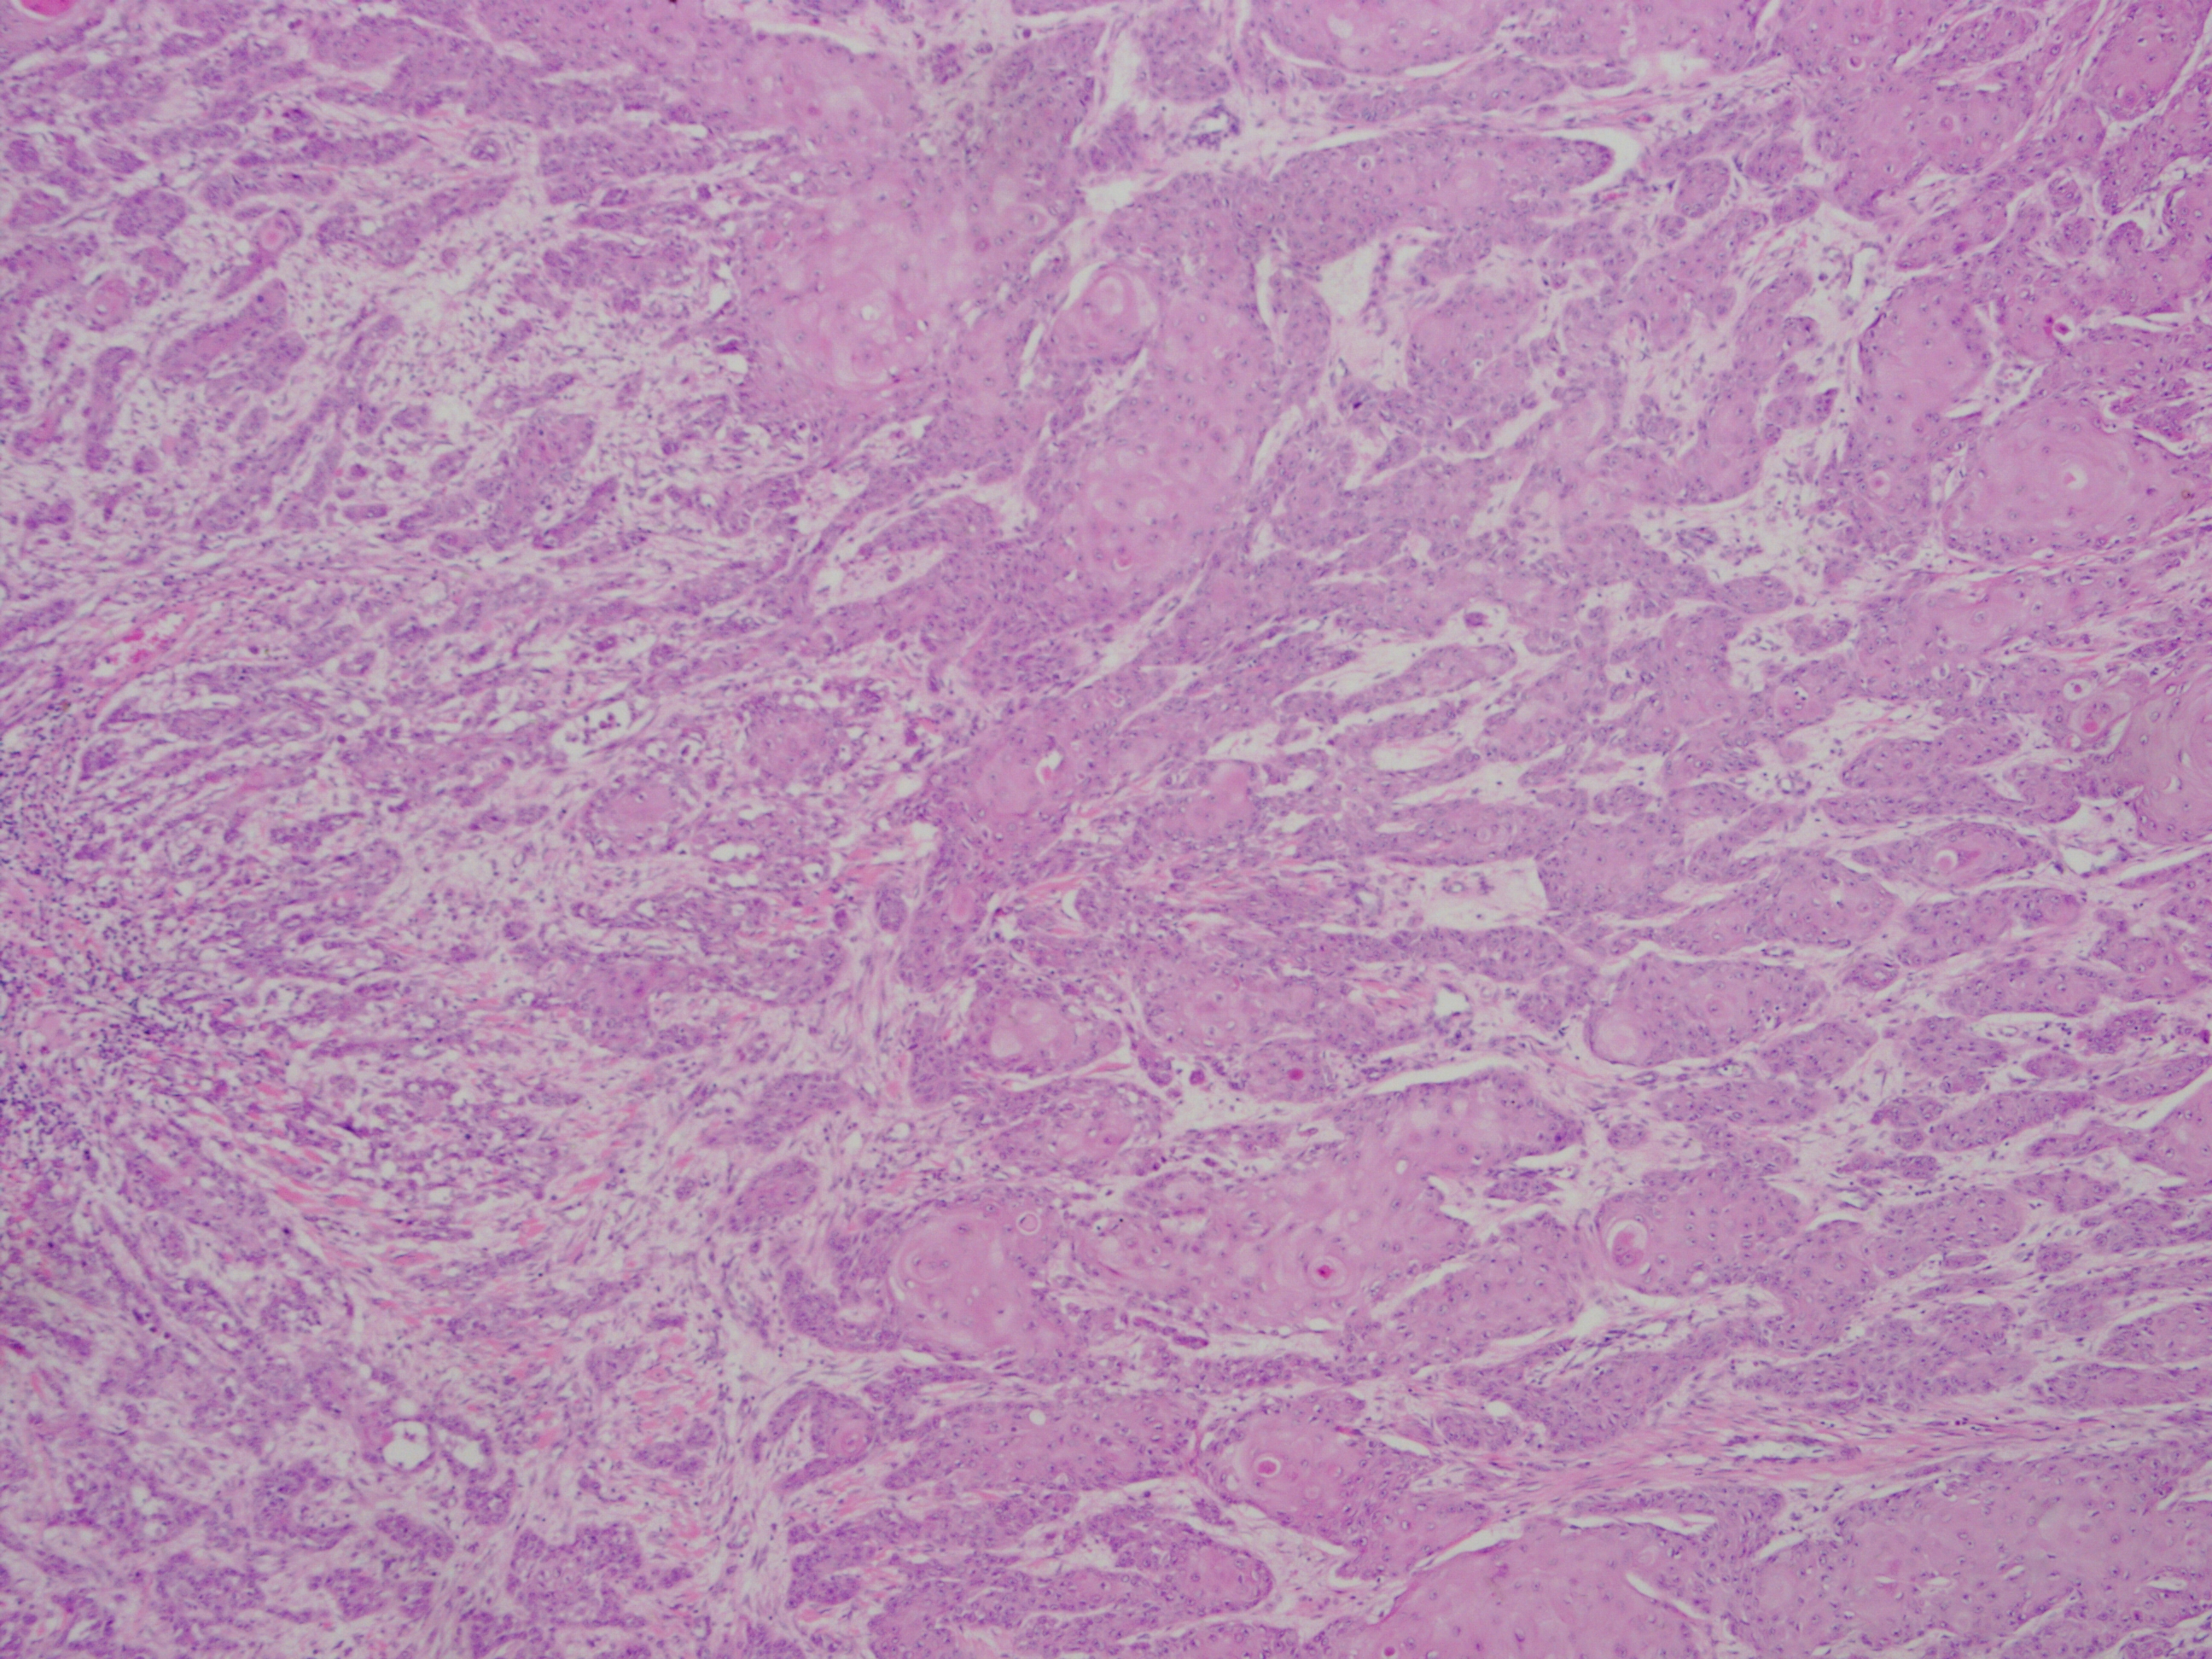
Figure 1. H&E, original magnification x40.
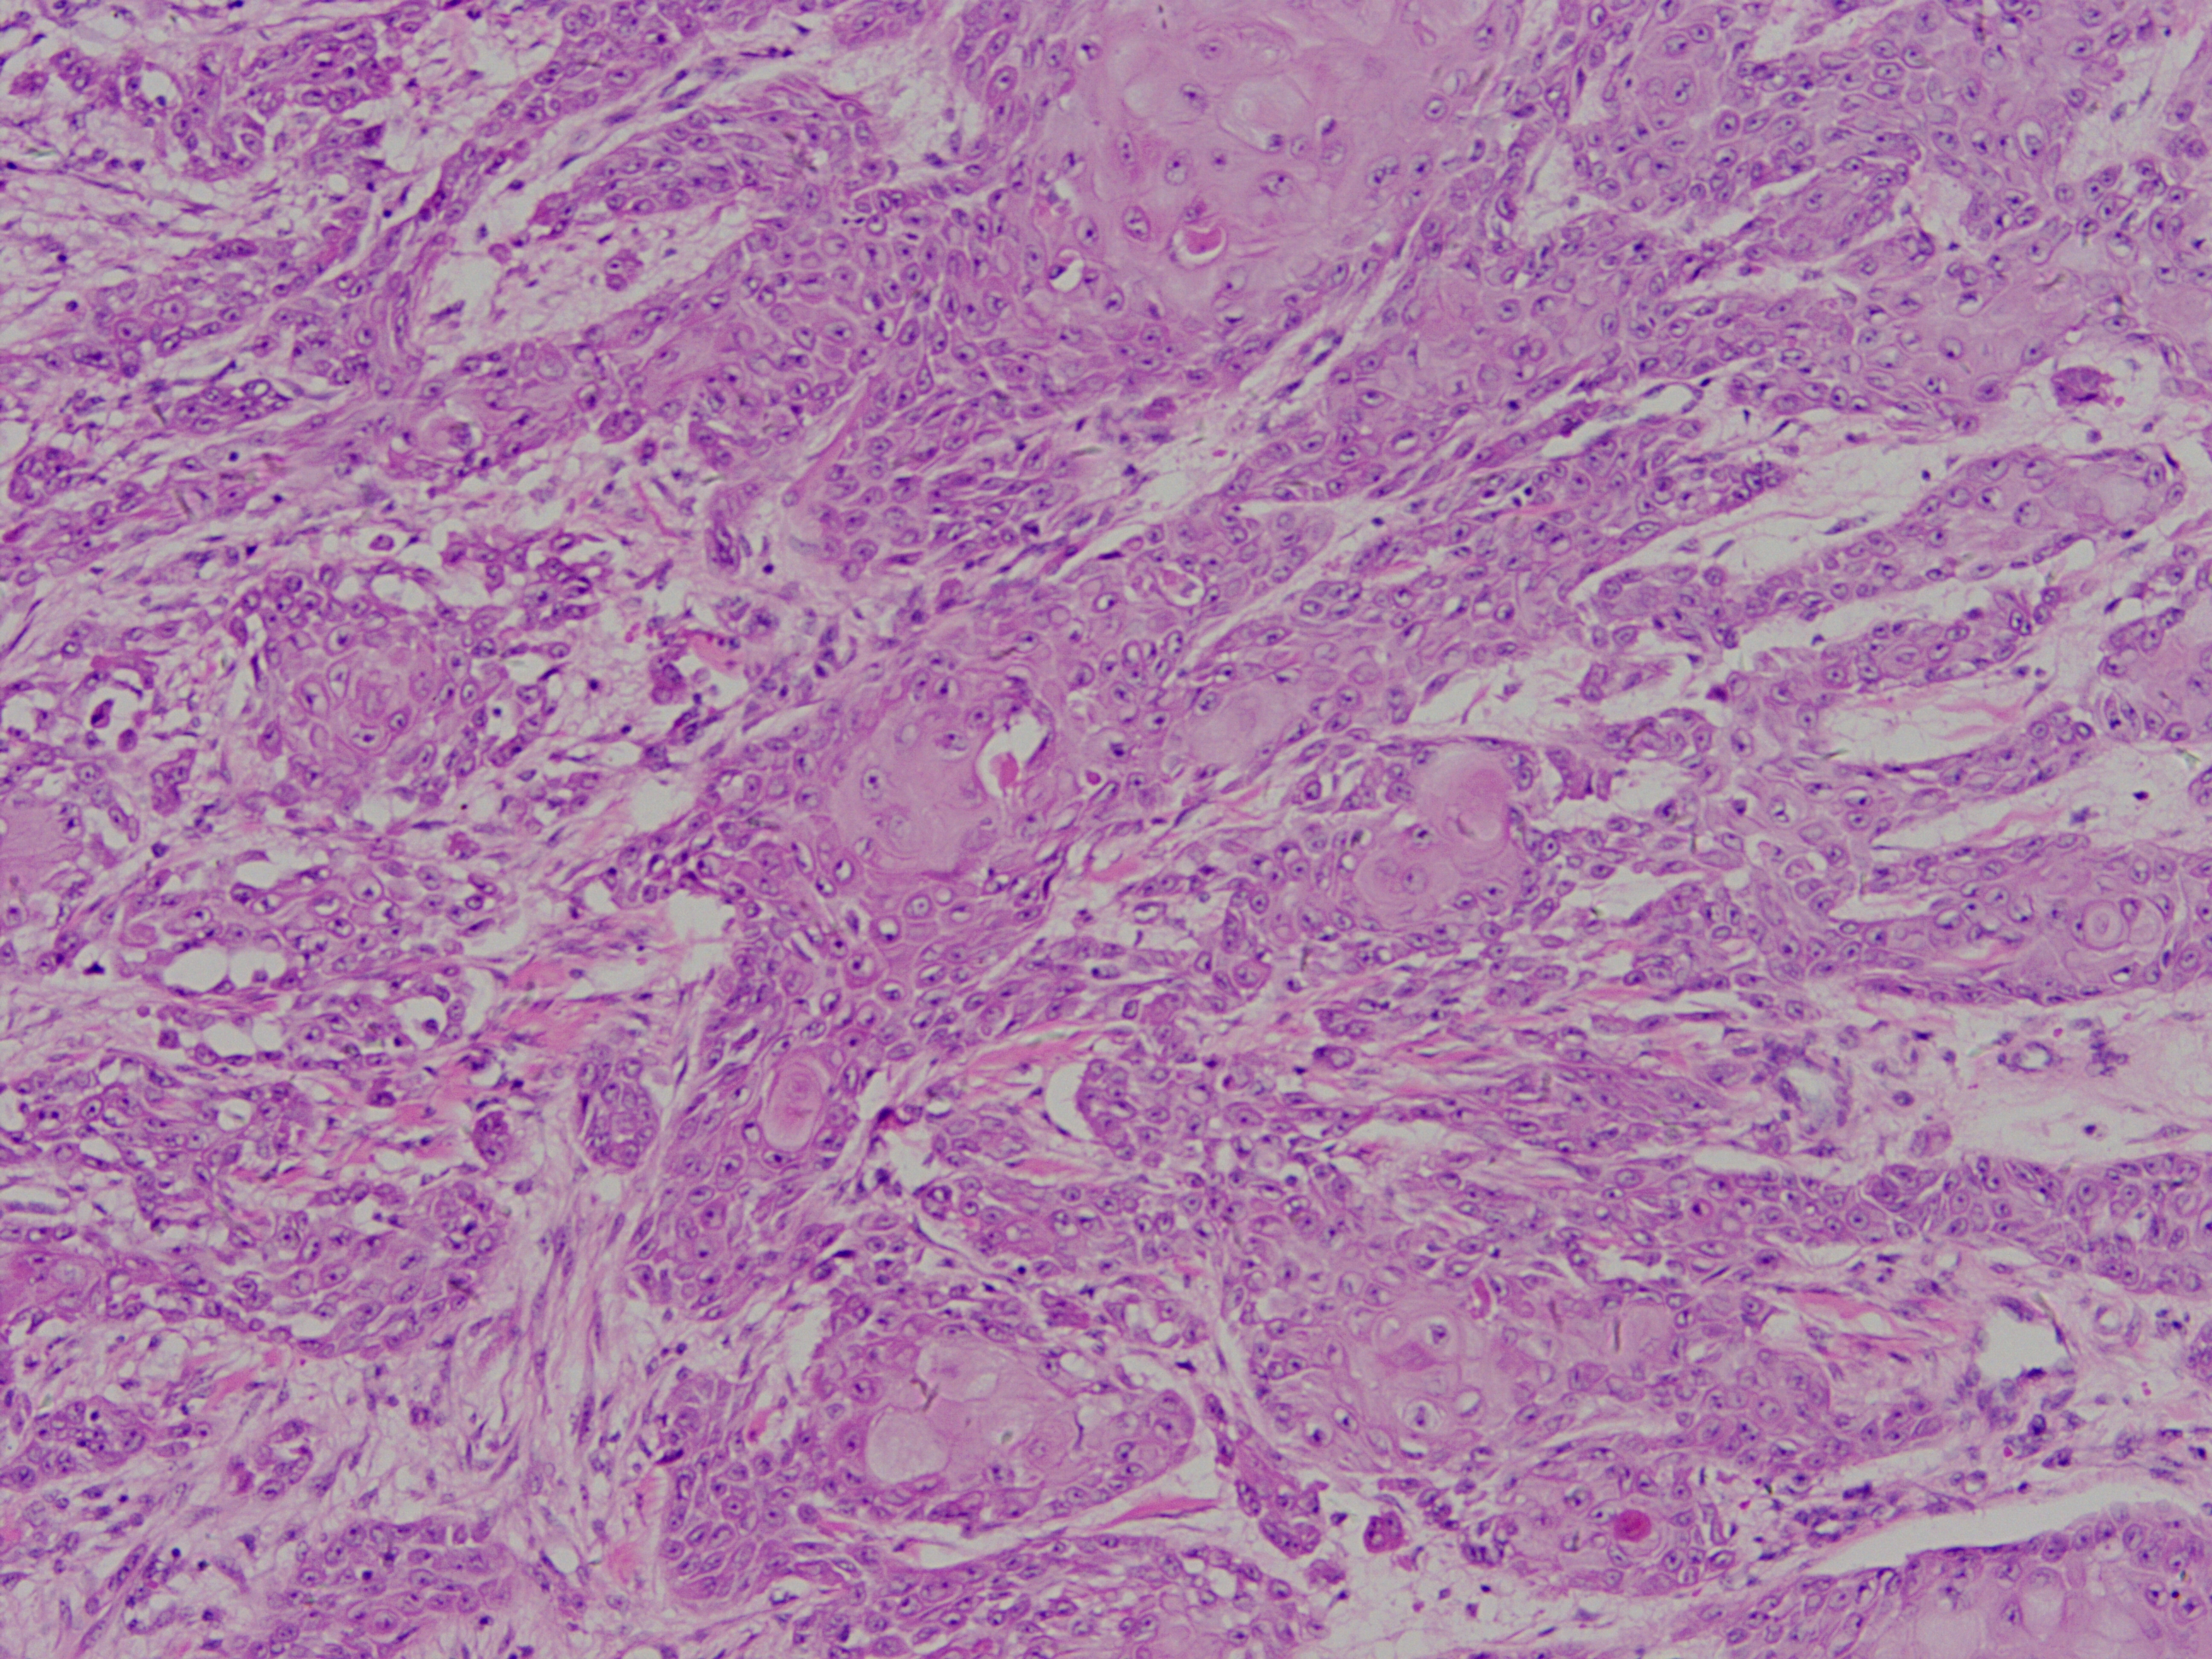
Figure 2. H&E, original magnification x100.
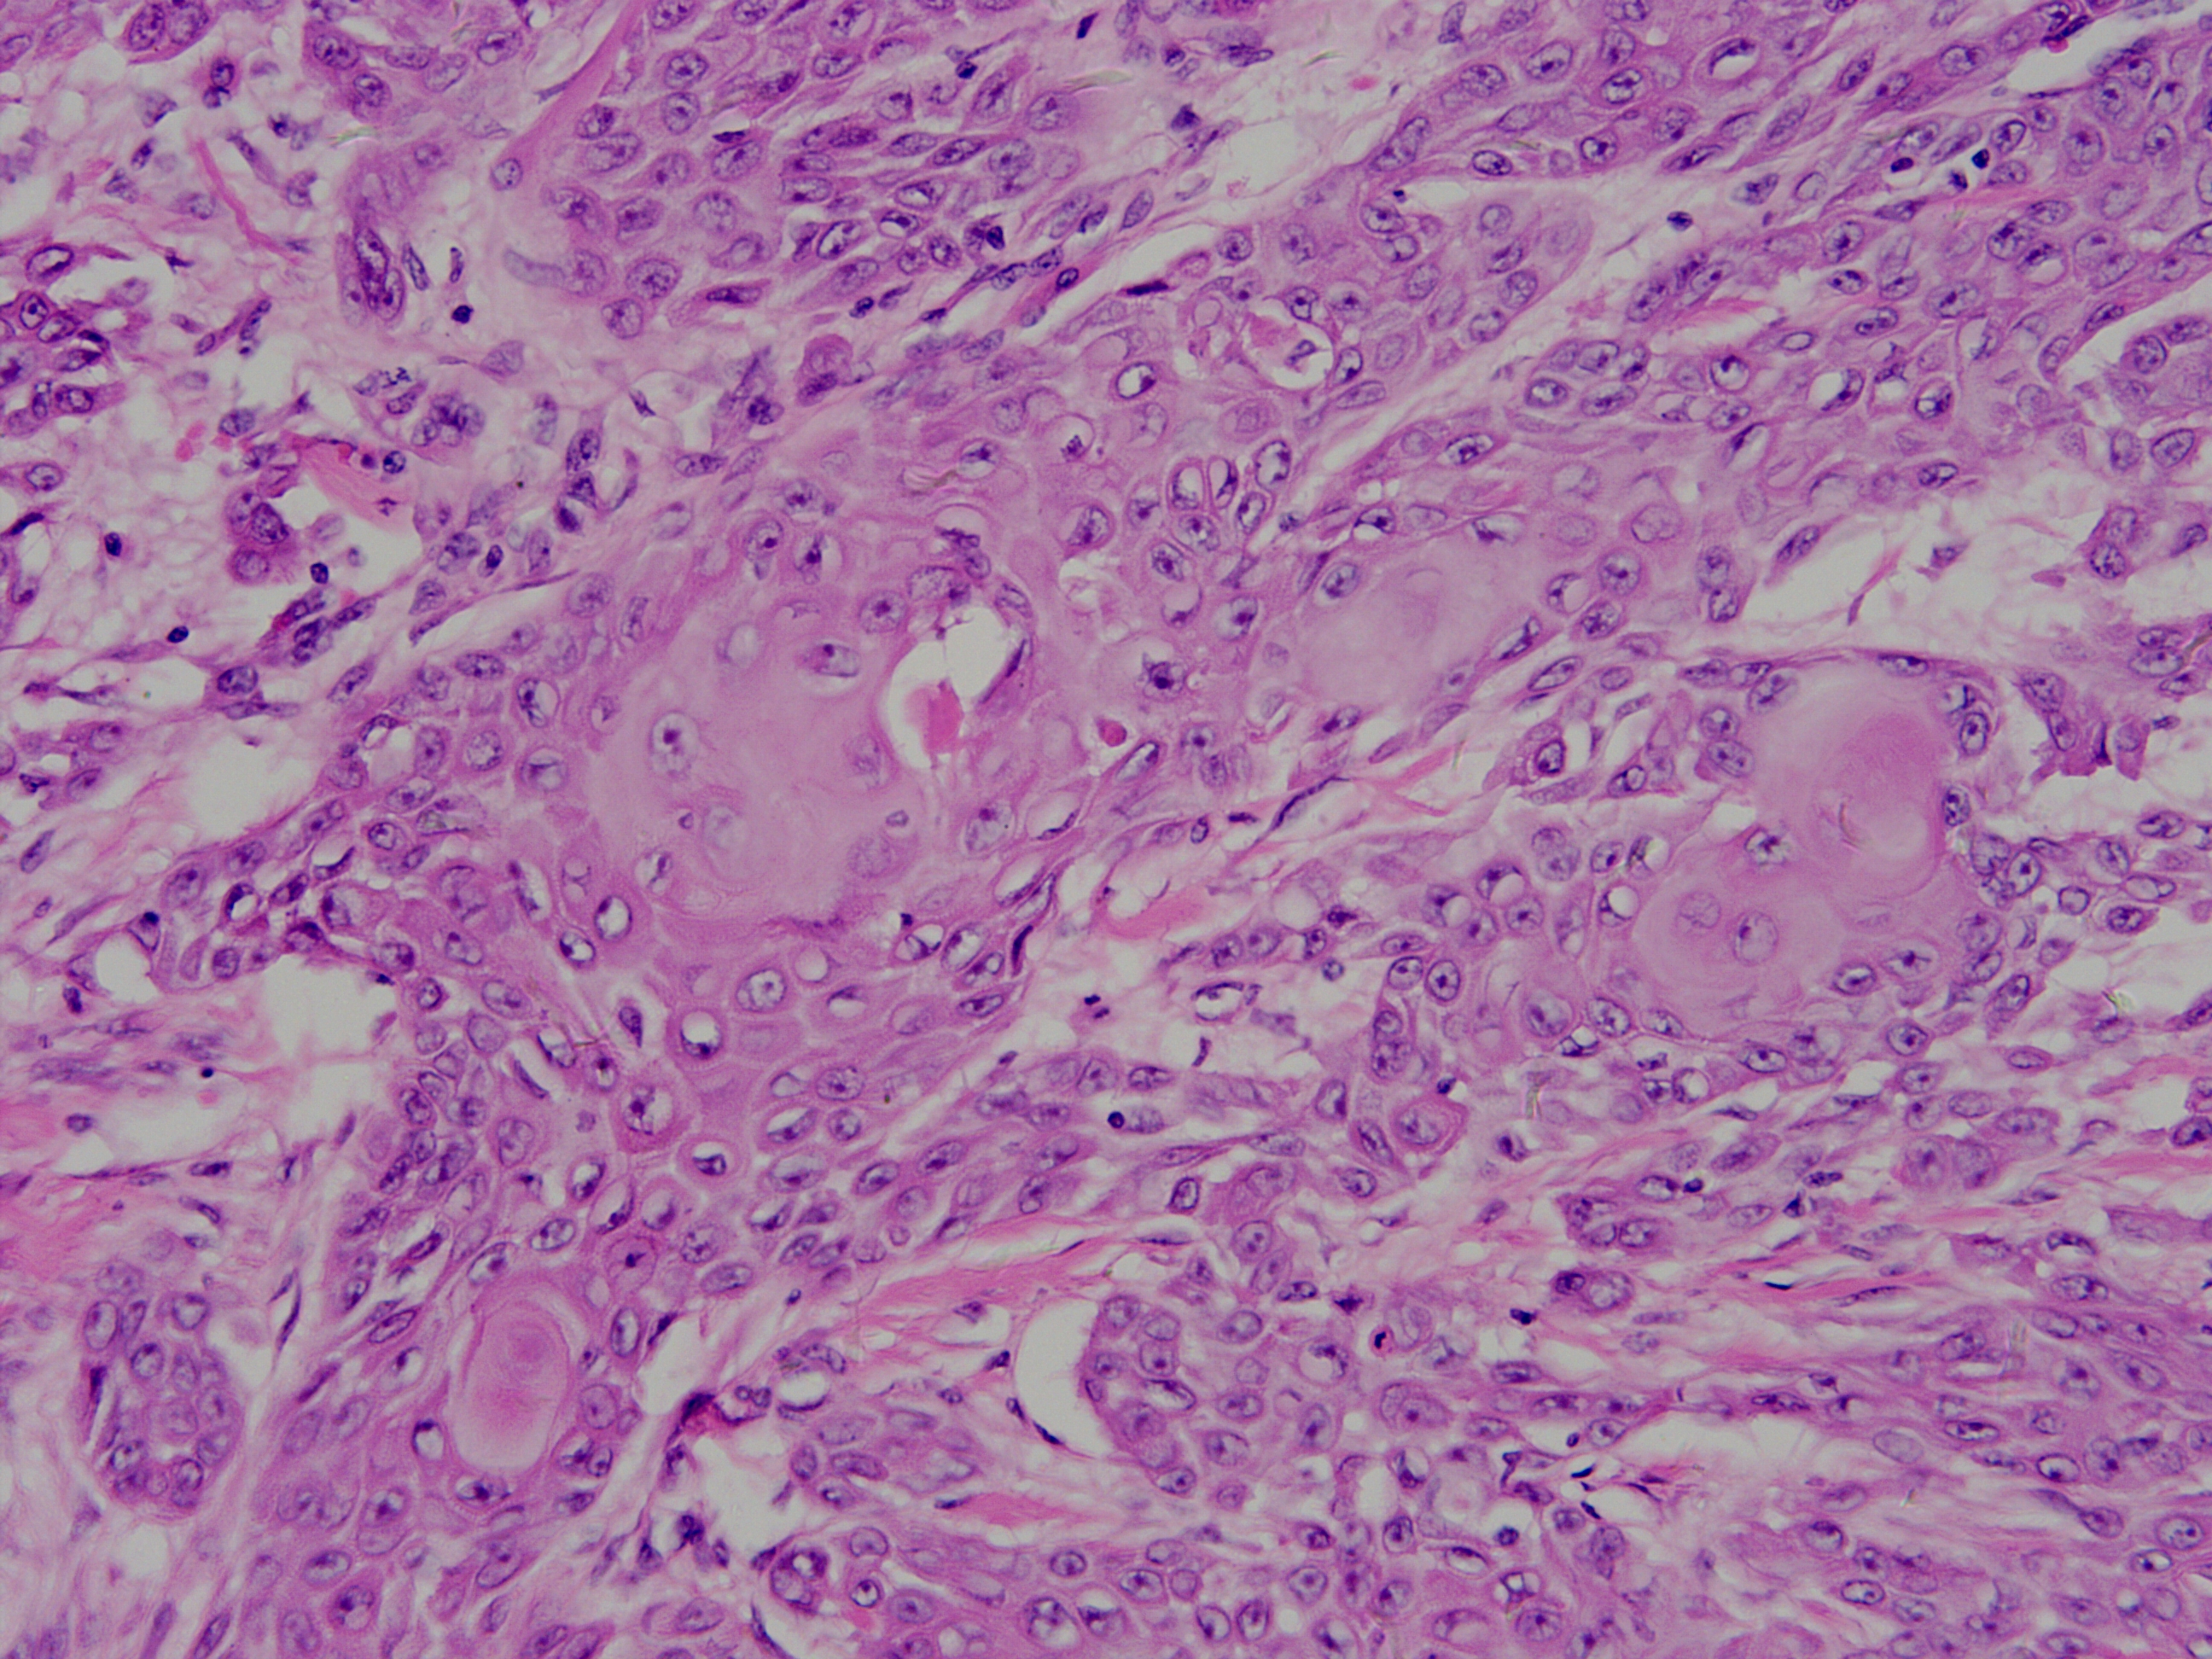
Figure 3. H&E, original magnification x200.
Three views of one area: a lesion removed from the inner cheek, stained with H&E, showing the core of the tumor.
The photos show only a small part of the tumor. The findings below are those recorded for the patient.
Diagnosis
Well differentiated squamous cell carcinoma of the buccal mucosa.
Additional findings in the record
No evidence of perineural invasion, intravascular tumor emboli or regional lymph node metastasis is recorded. The record gives the surgical margin as negative.